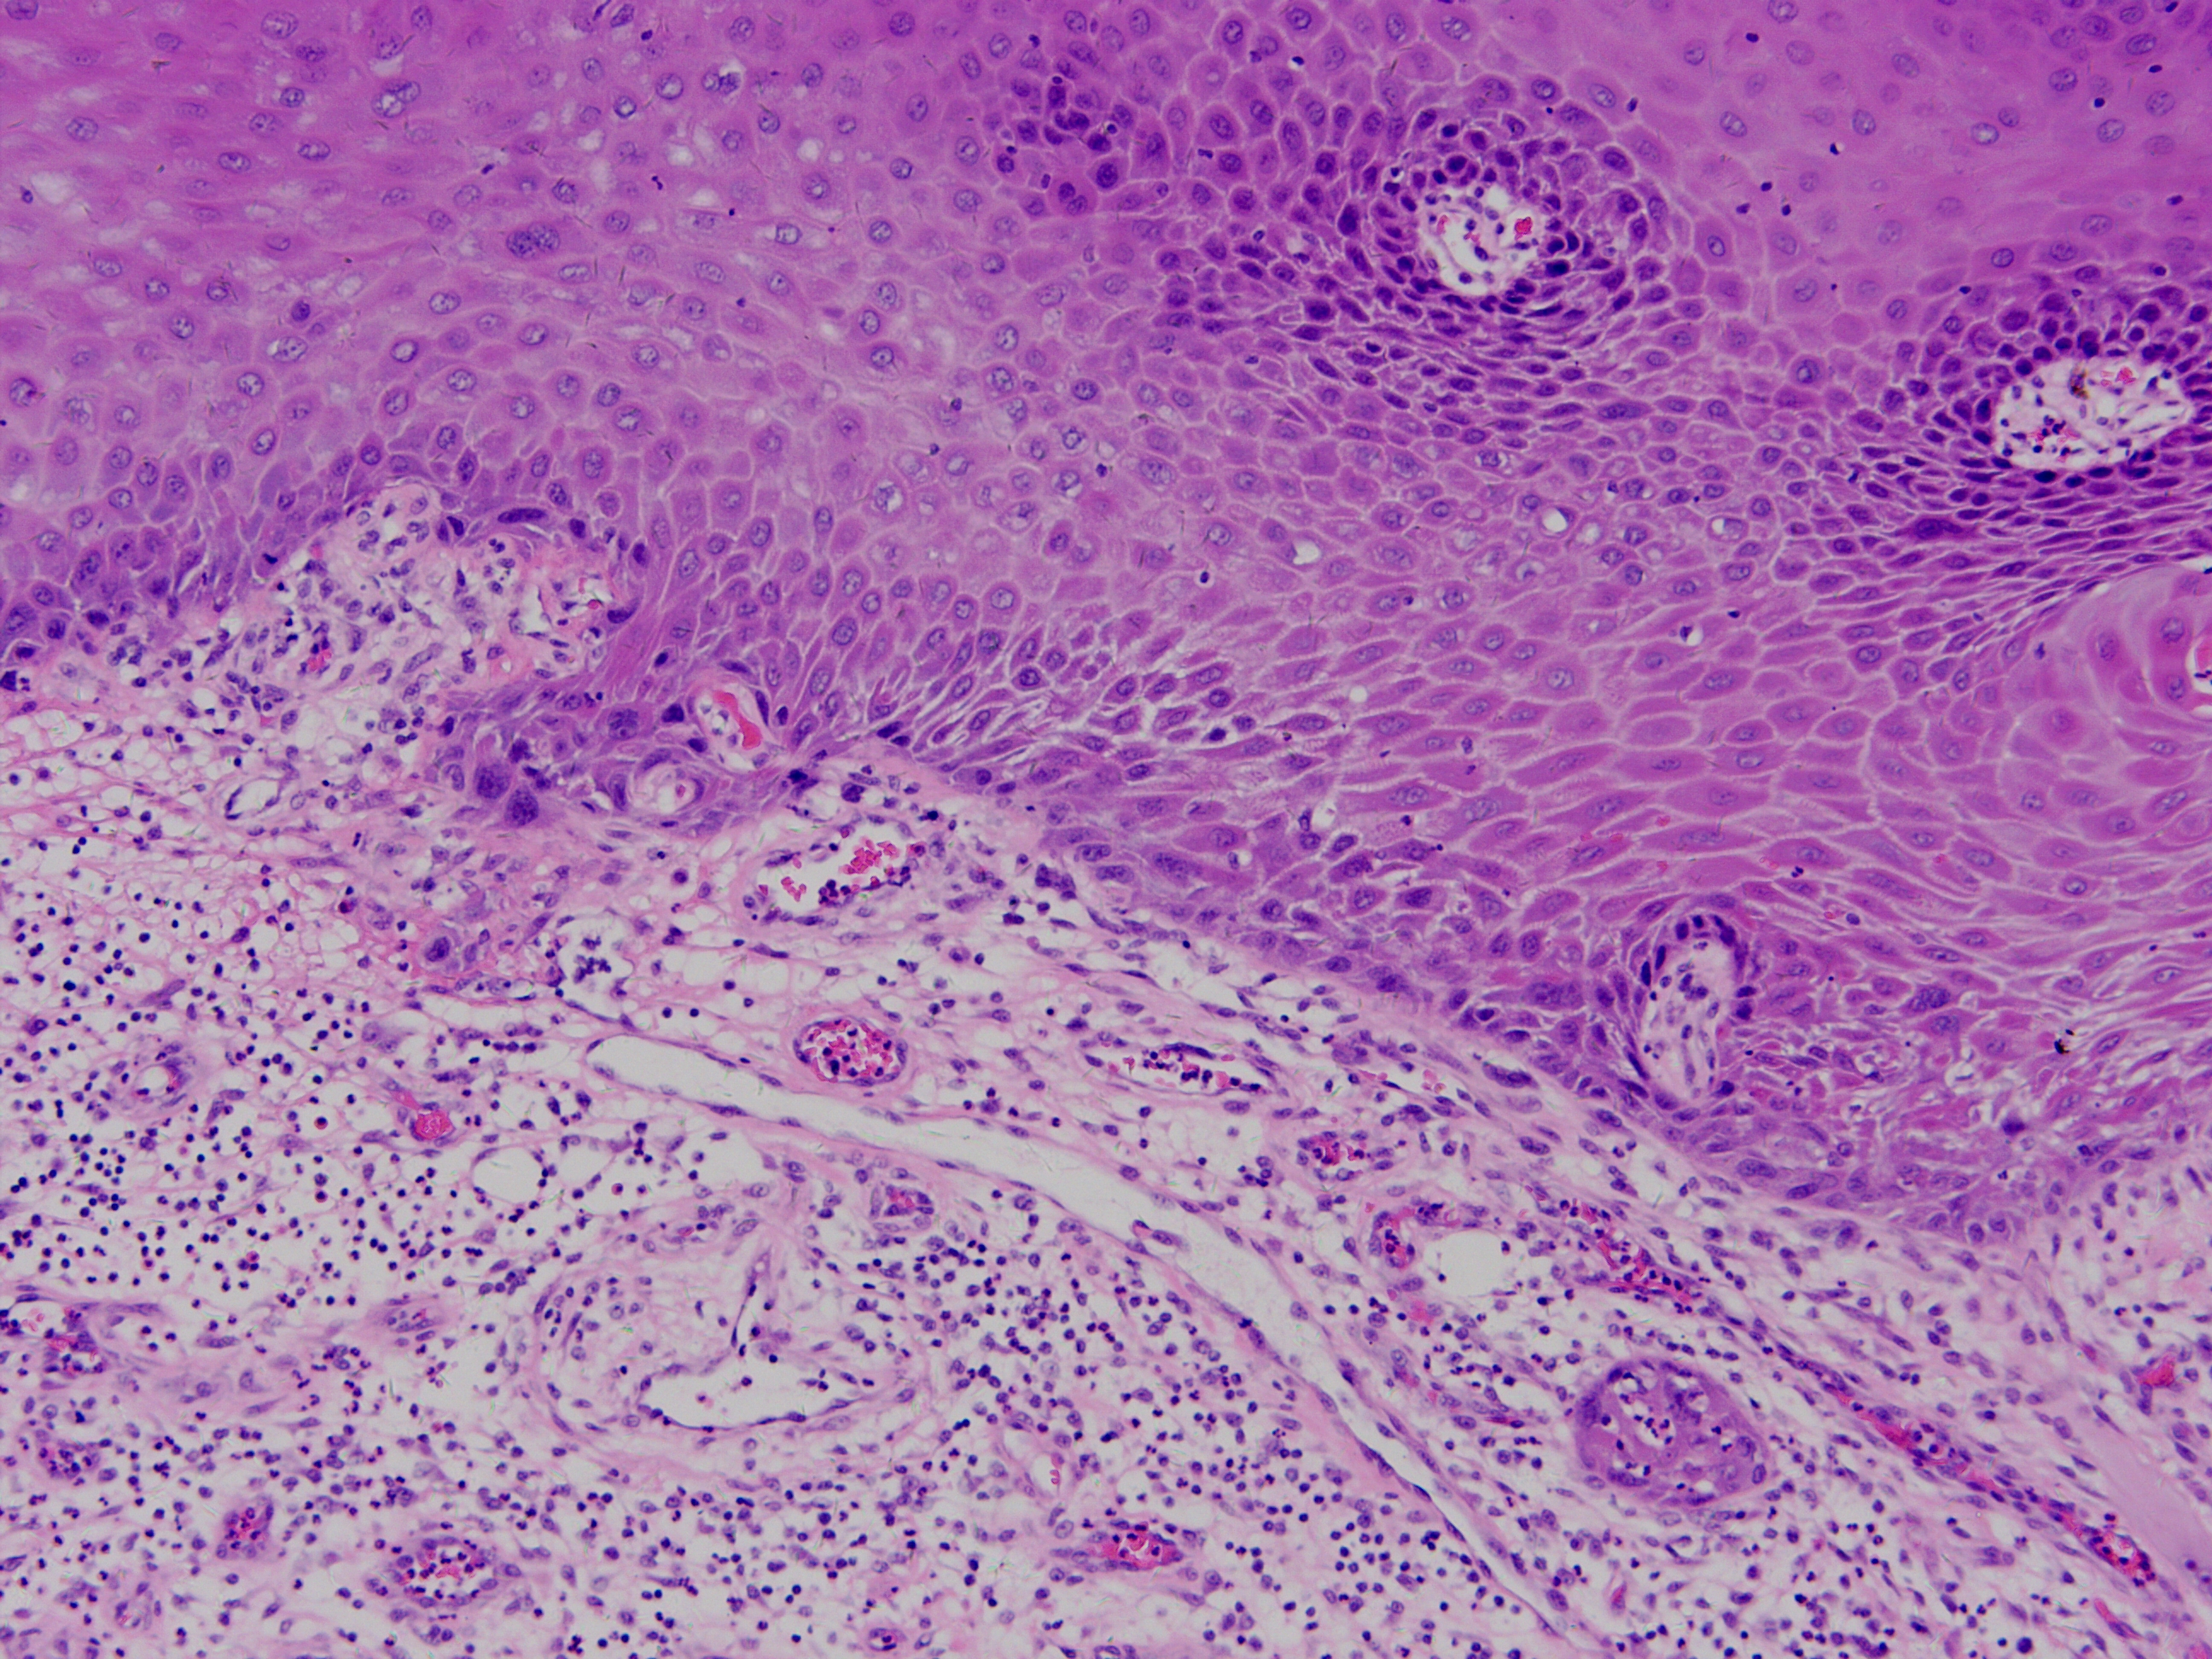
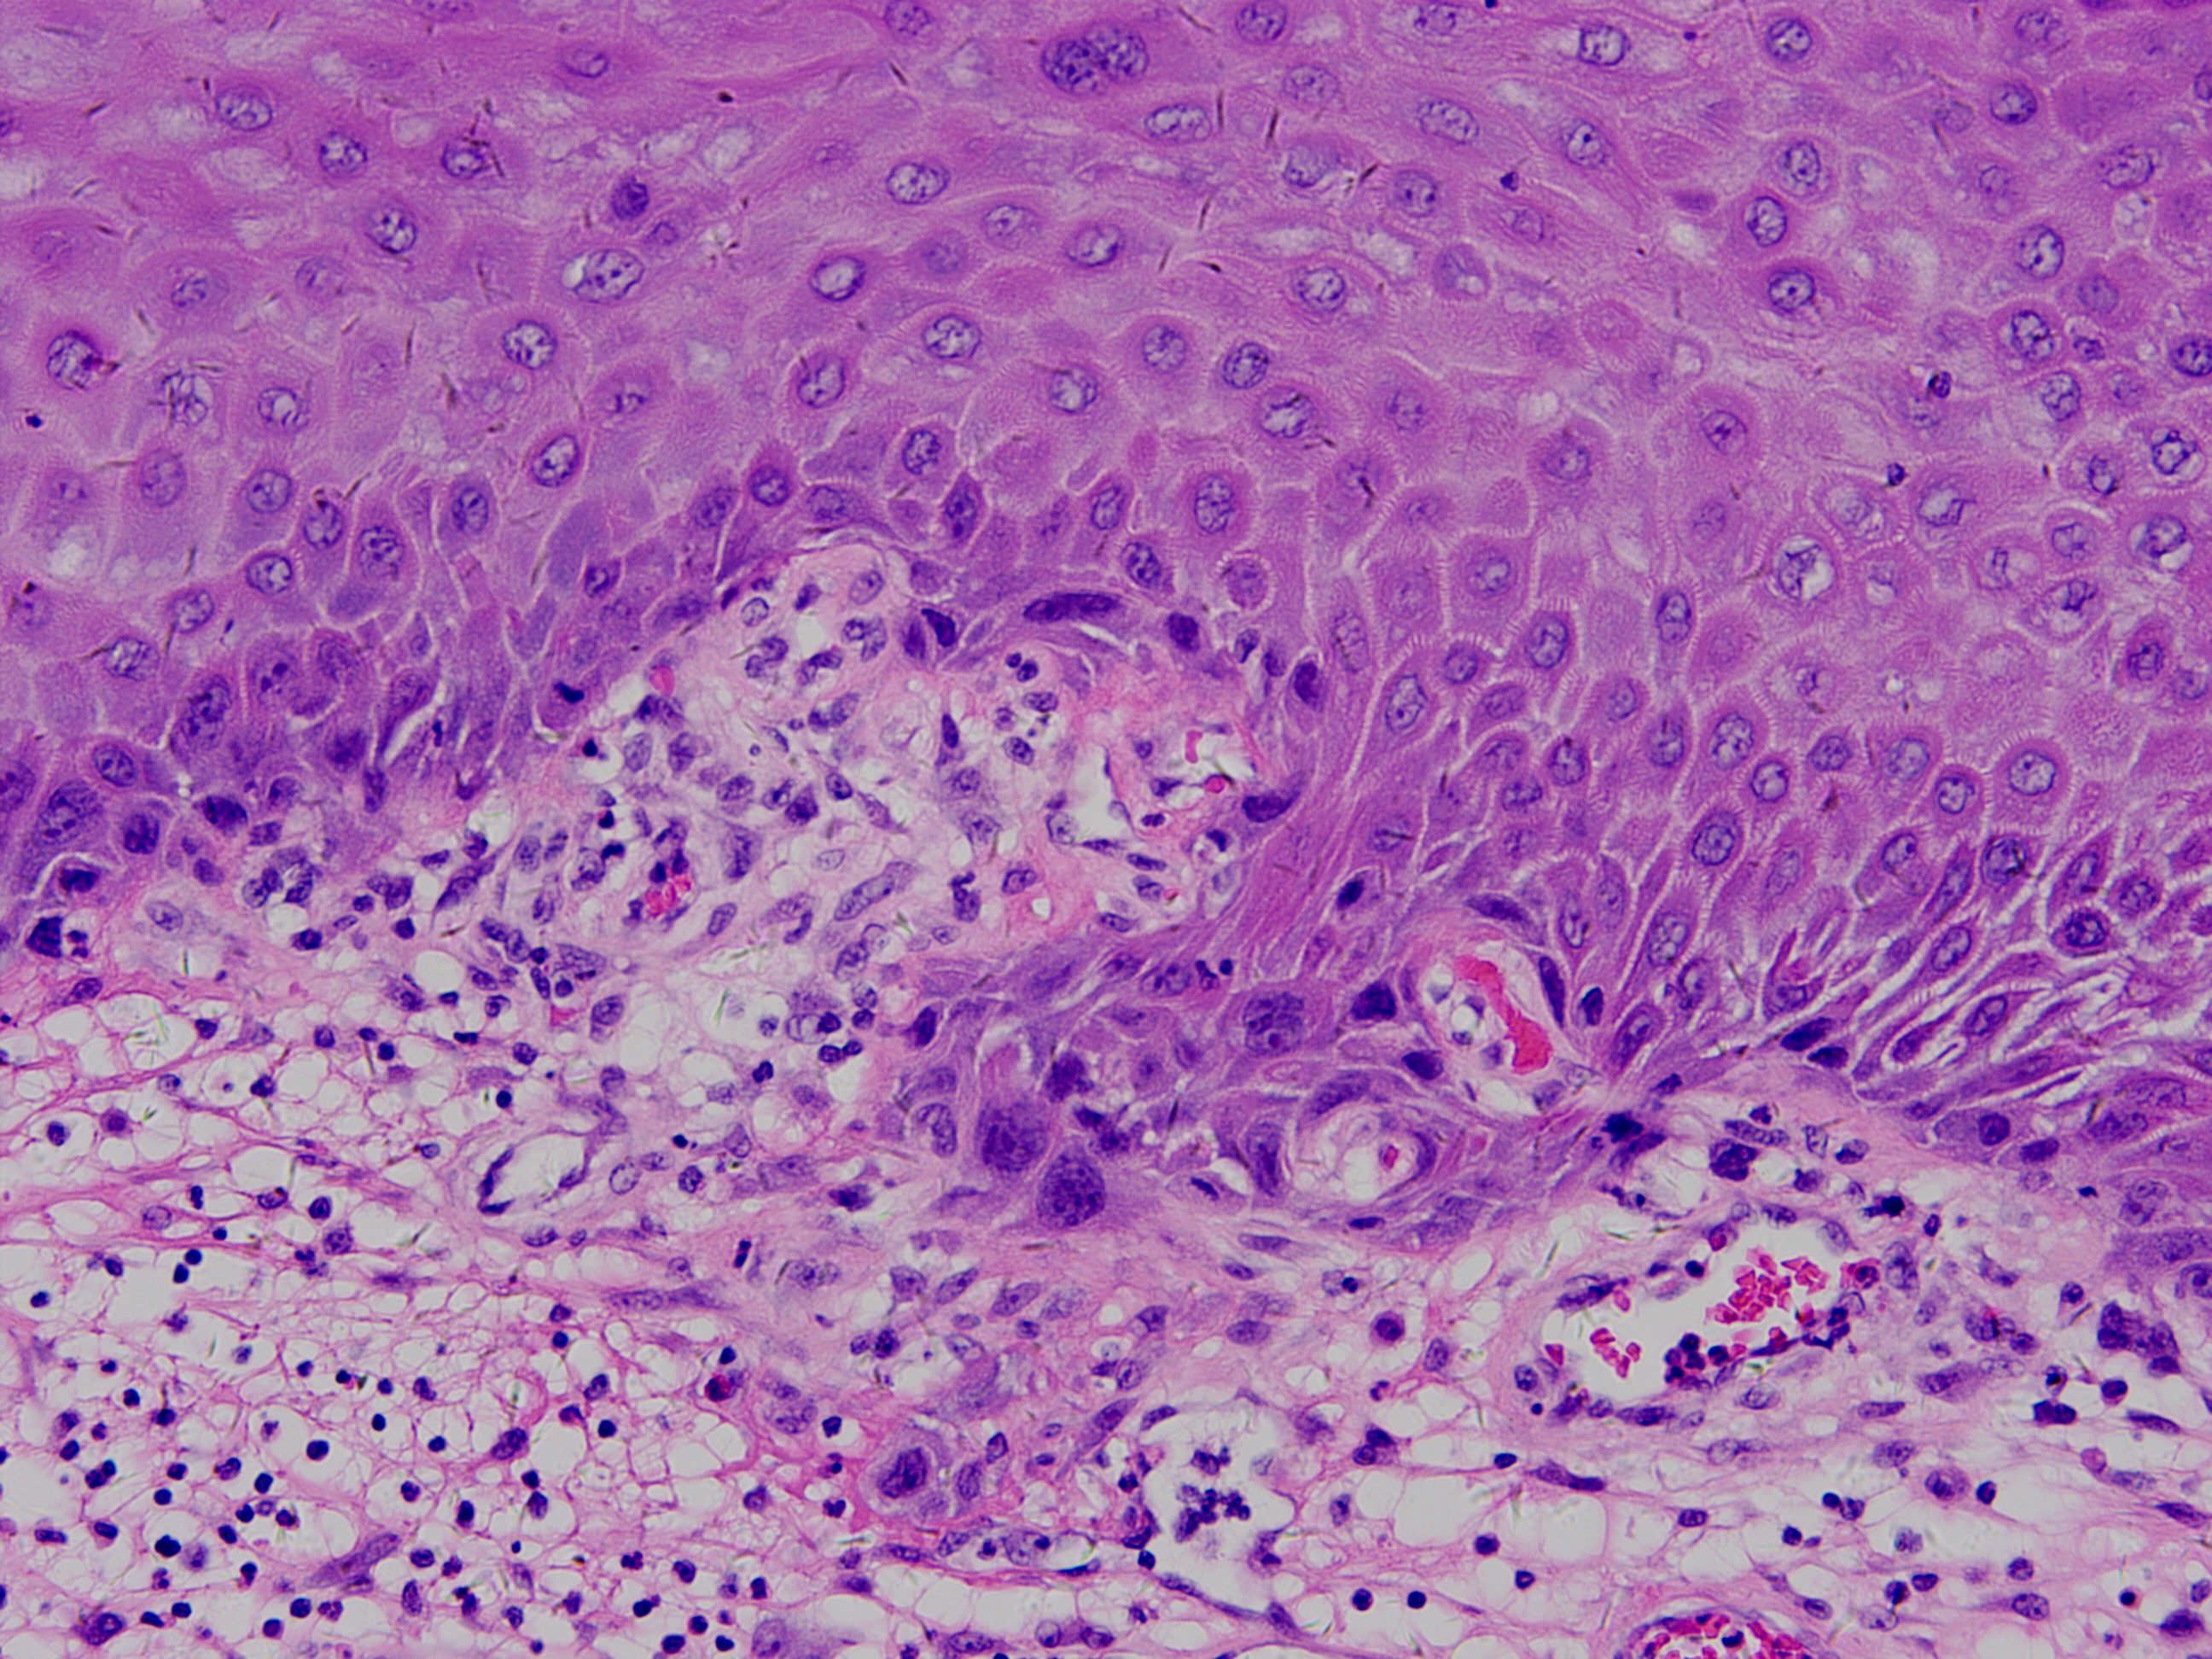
H&E-stained tissue from a patient who had surgery for a lesion of the tongue. The photos show the core of the tumor.
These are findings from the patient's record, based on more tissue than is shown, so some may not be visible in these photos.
The patient's tumor was reported as squamous cell carcinoma (SCC), well differentiated. The record does not list perineural invasion (PNI), vascular invasion or lymph node metastasis. The record gives the resection margin as negative.